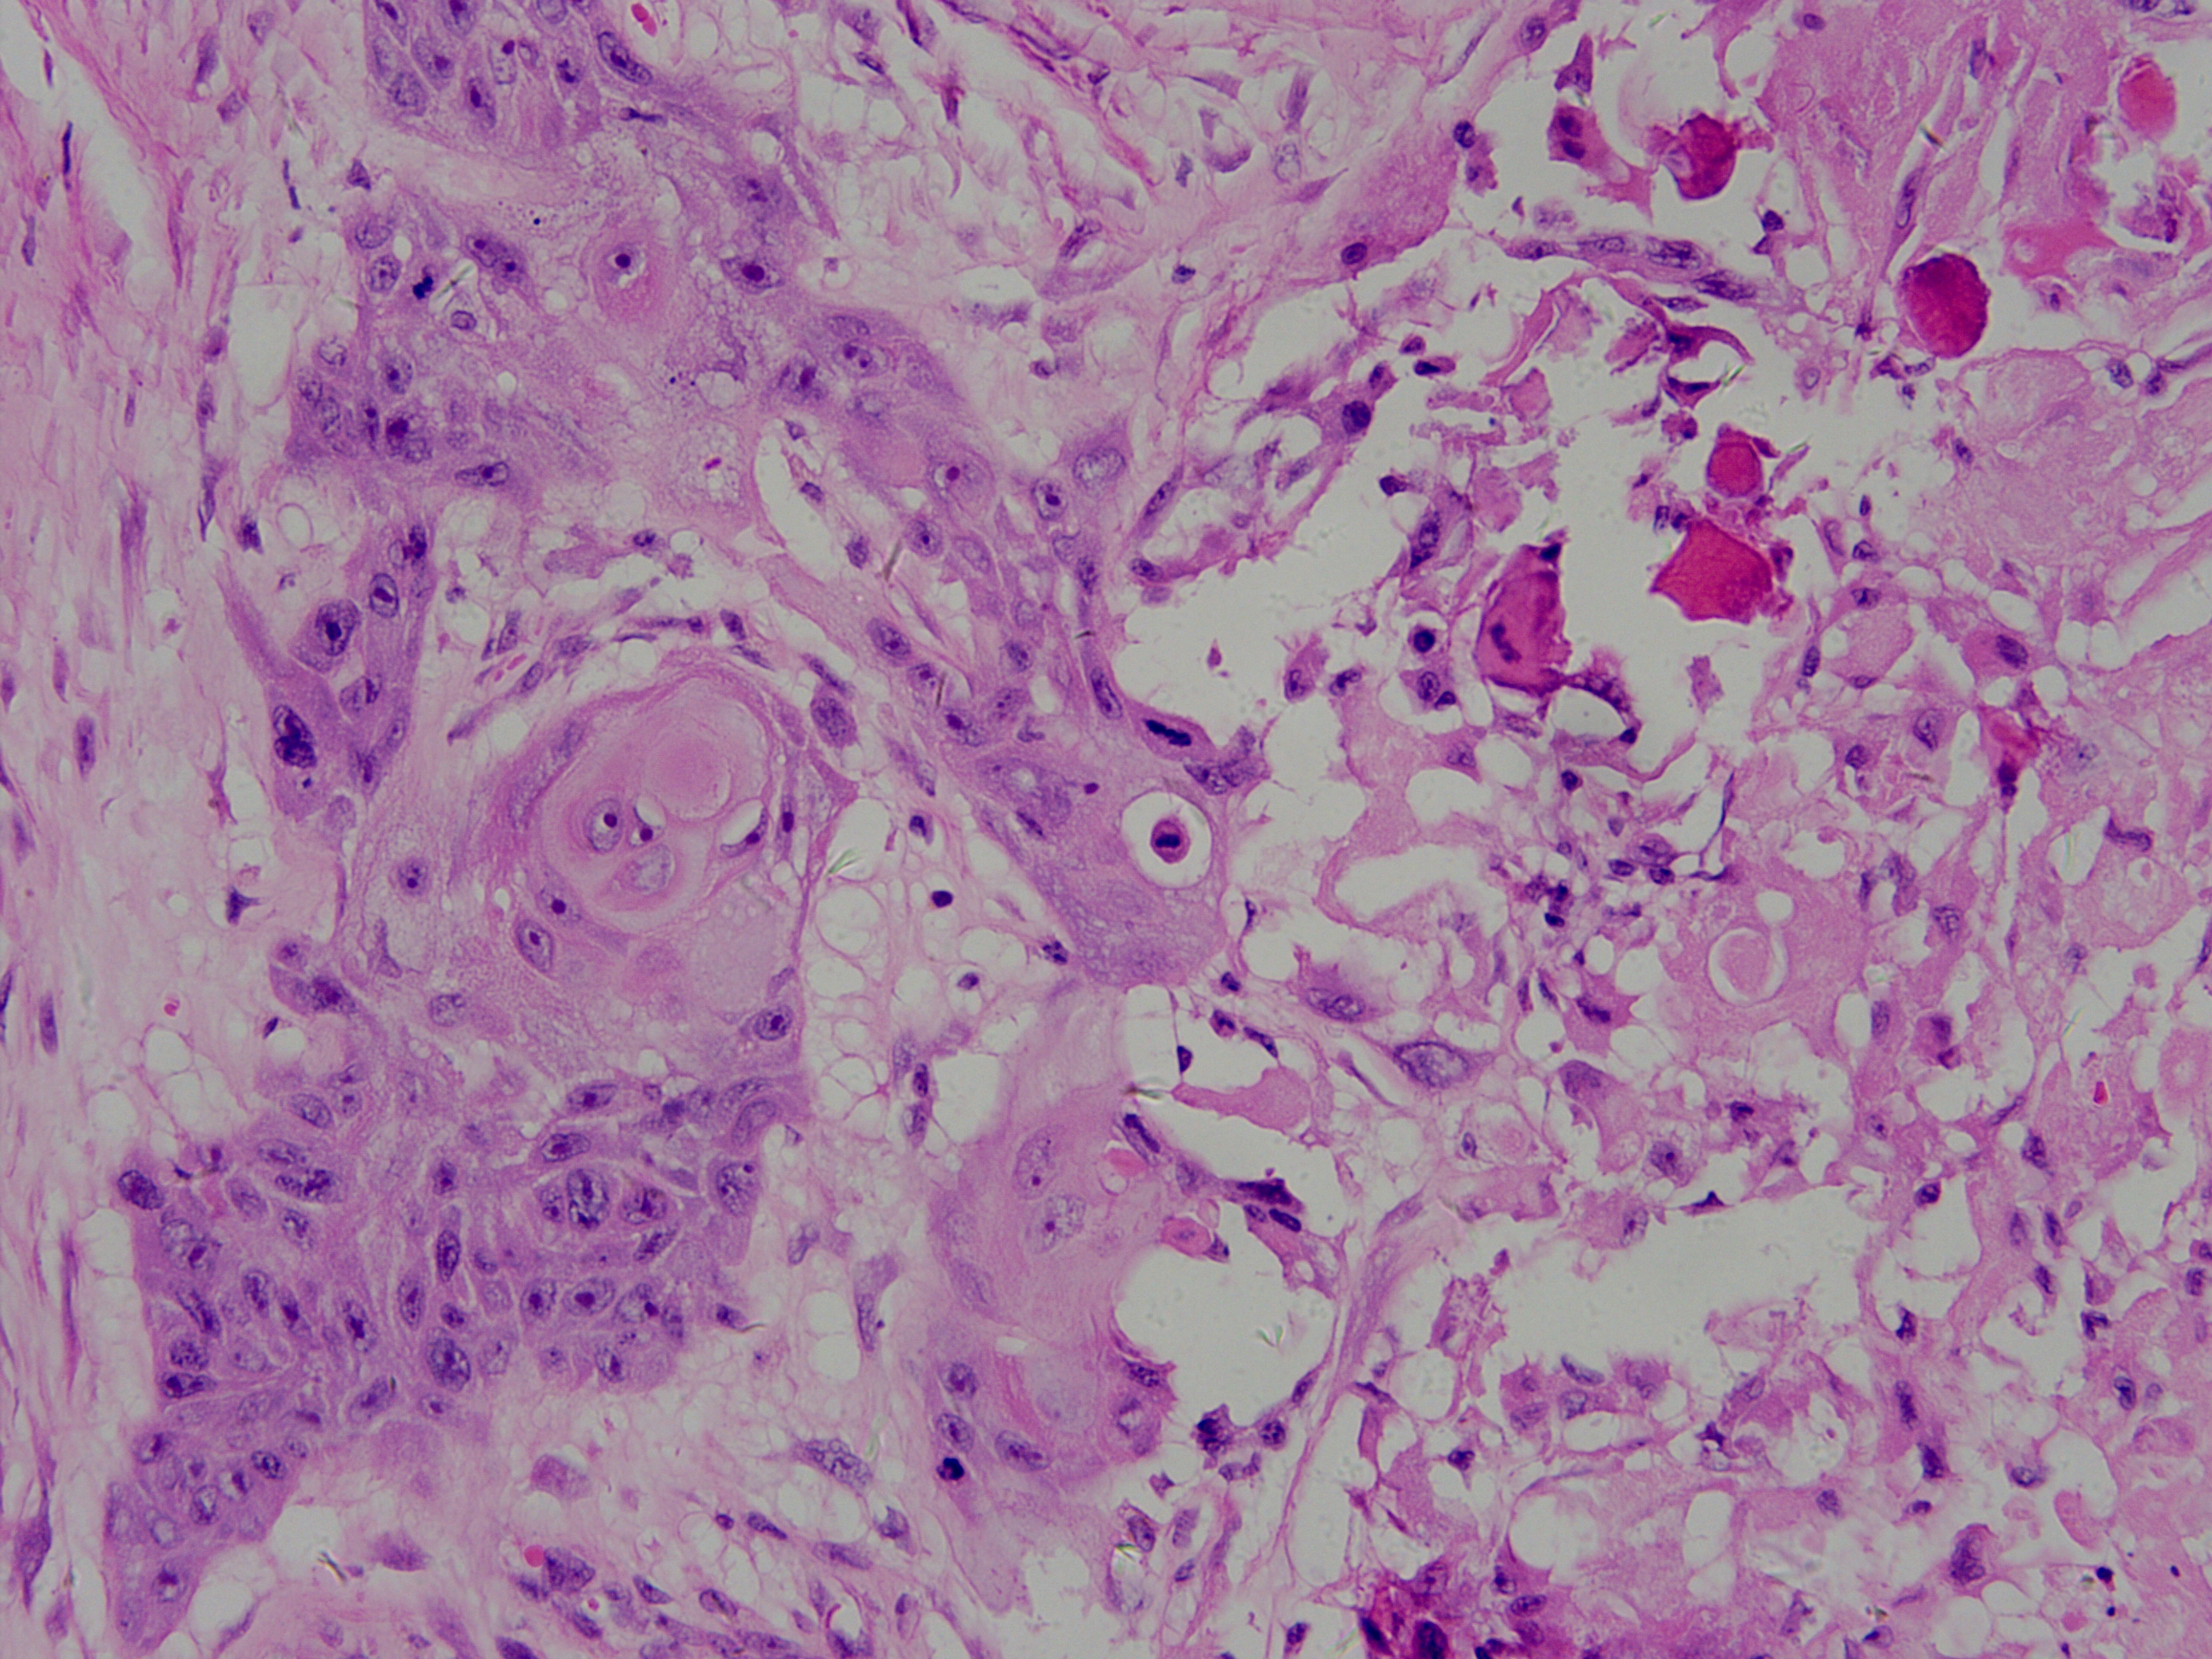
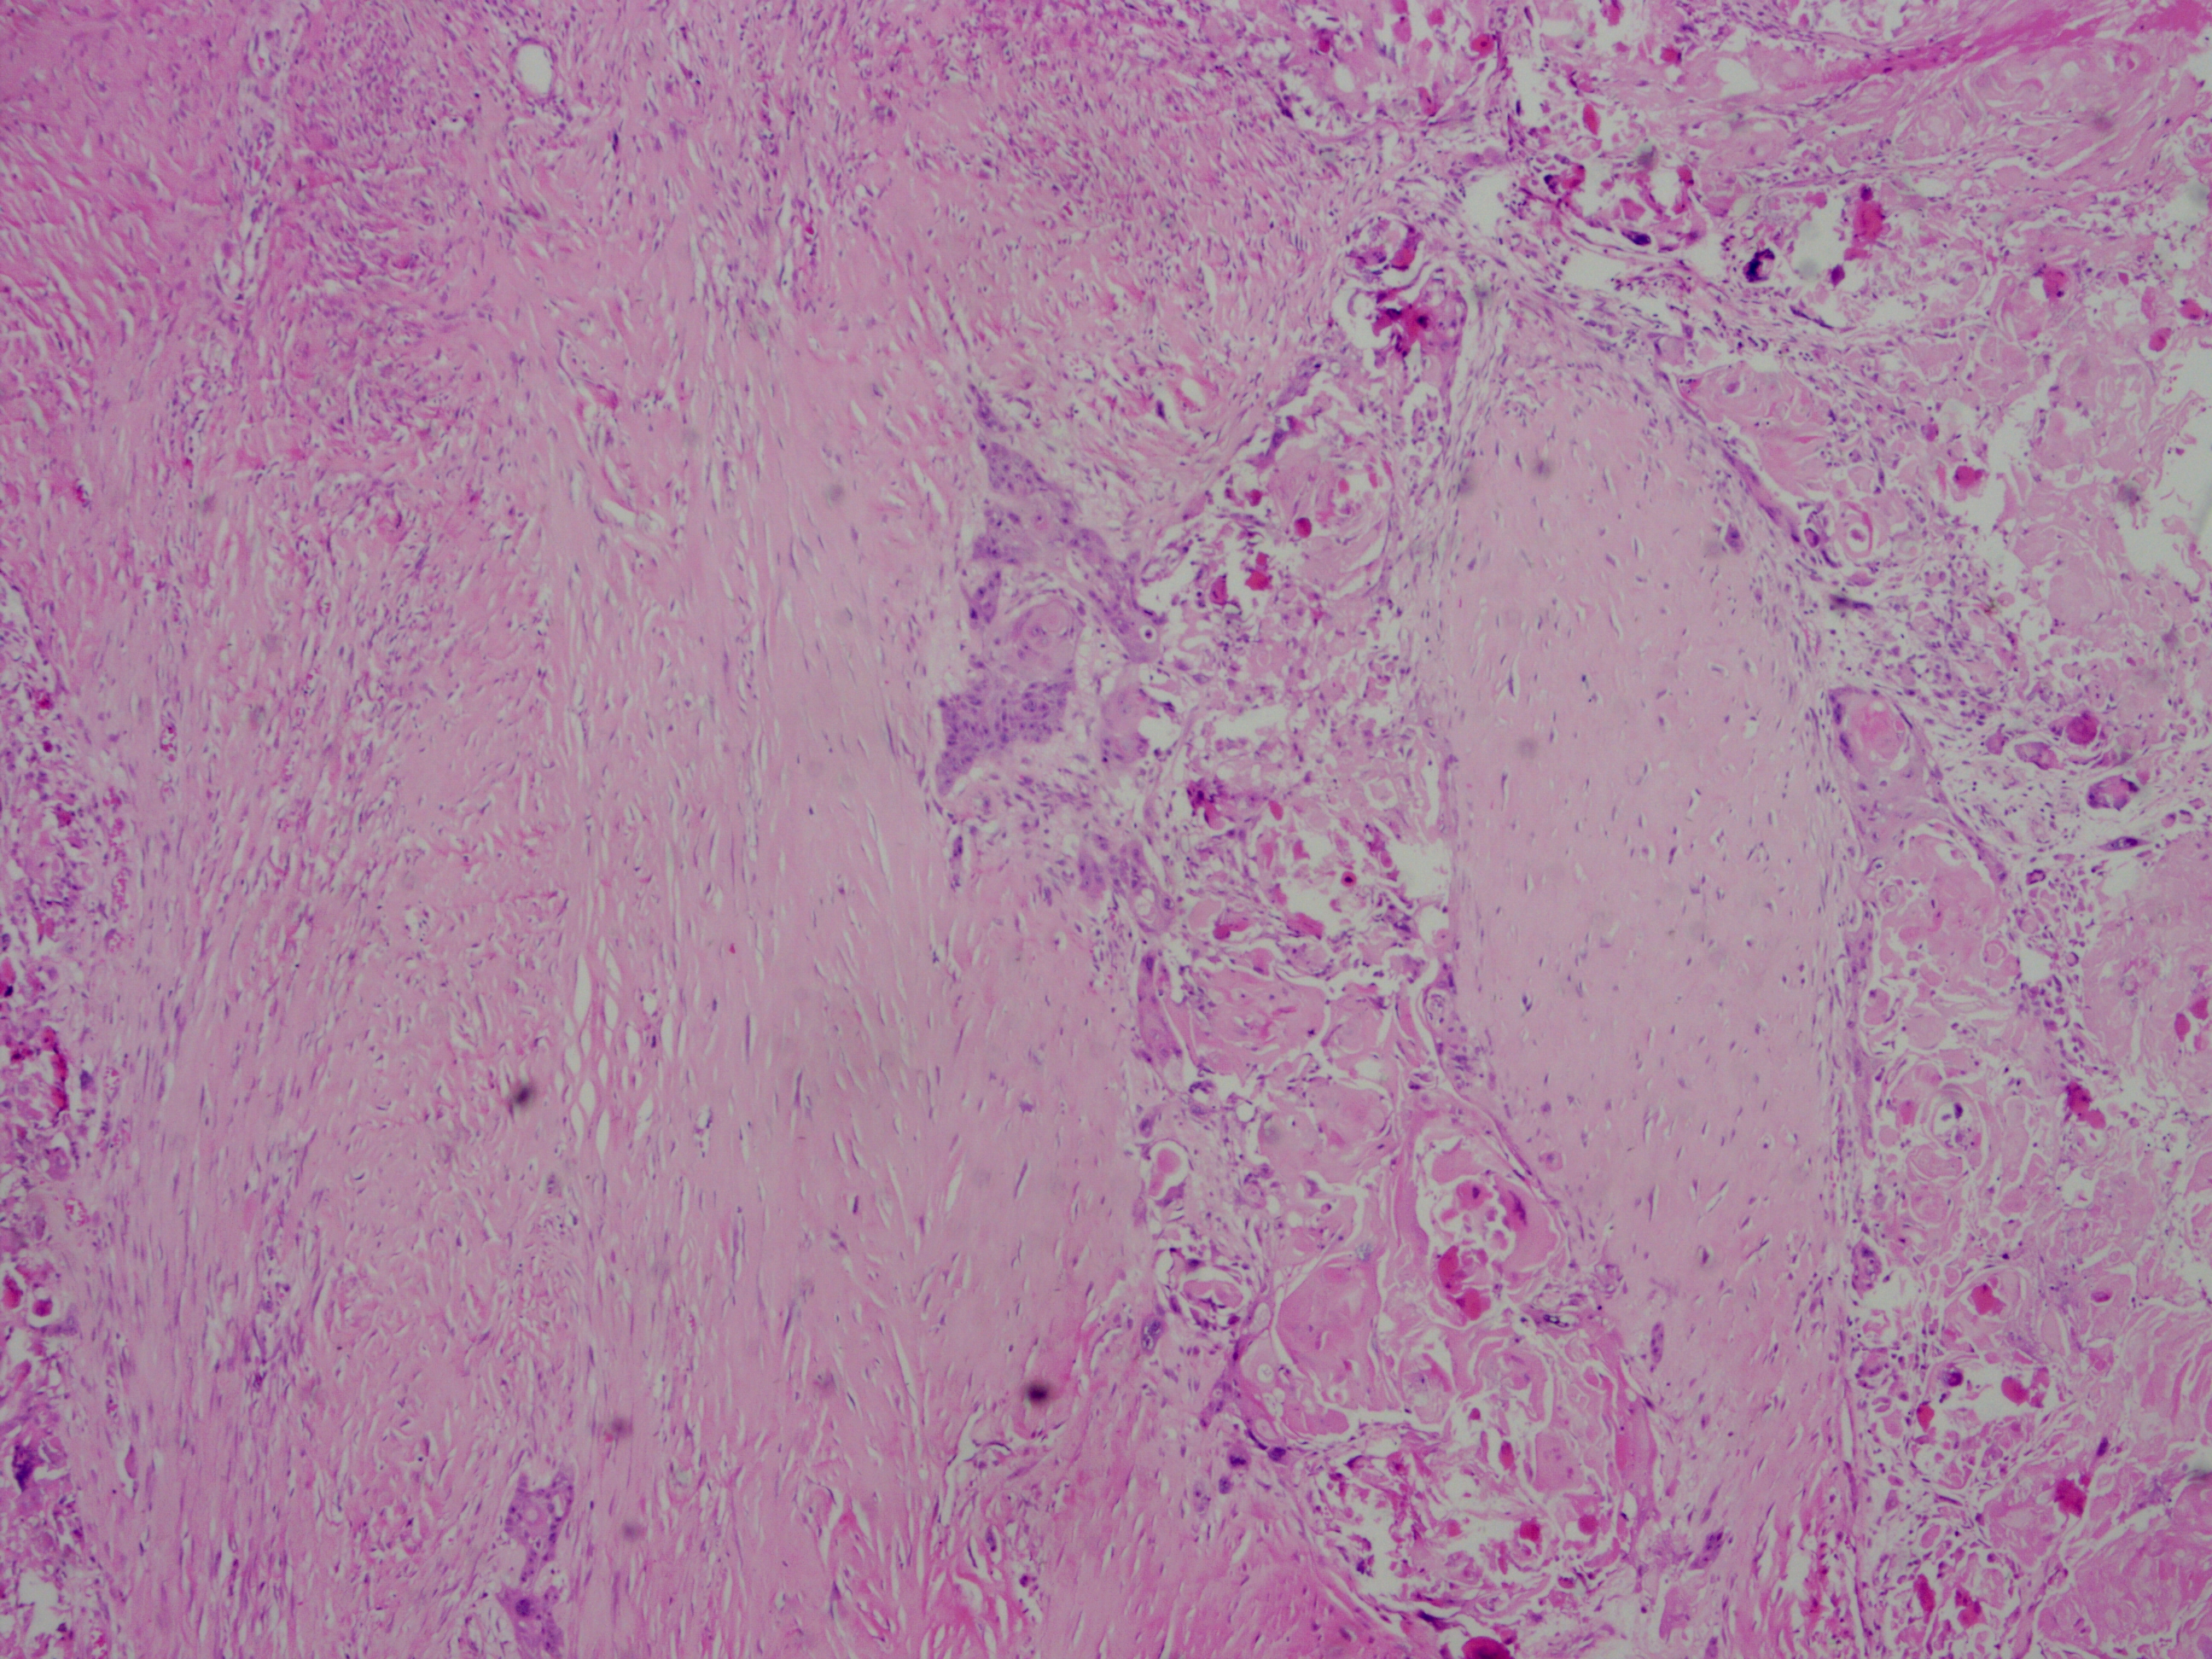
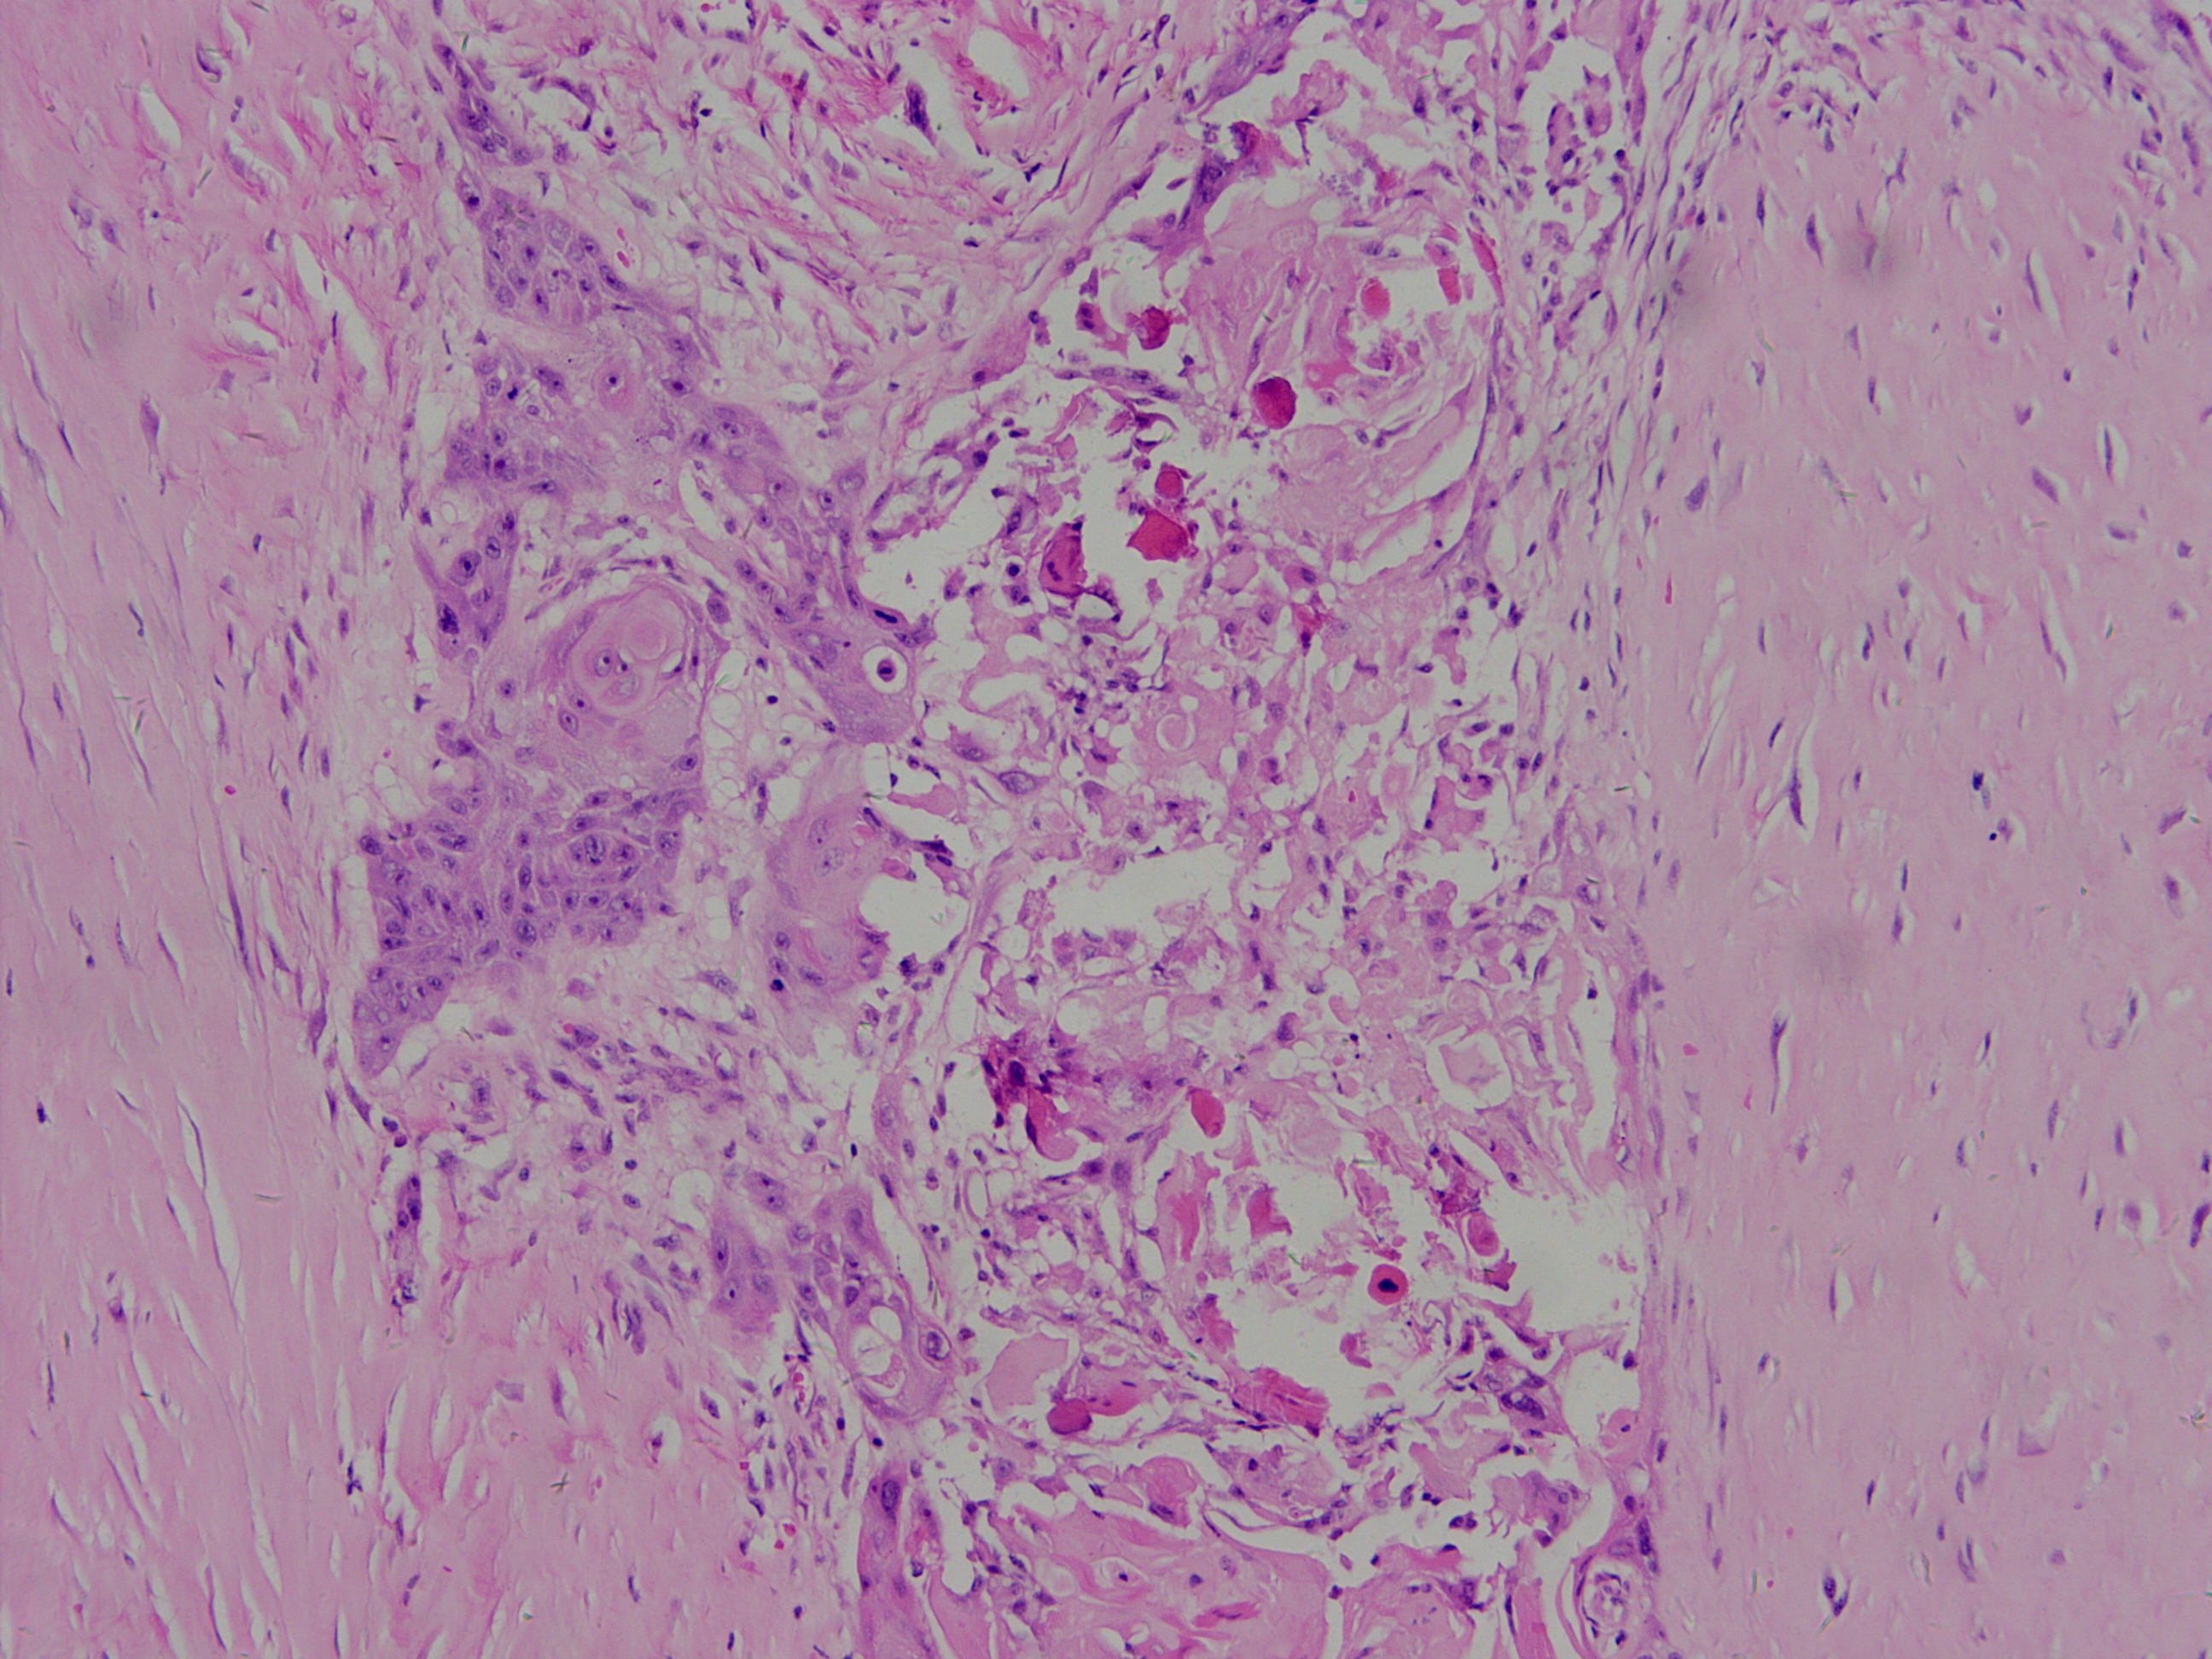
Formalin-fixed, paraffin-embedded tissue from the tongue, stained with H&E; three views of one area from the central part of the tumor with objectives of 20×, 4× and 10×, in that order.
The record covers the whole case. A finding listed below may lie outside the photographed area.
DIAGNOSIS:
Moderately differentiated oral squamous cell carcinoma.
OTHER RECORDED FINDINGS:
No evidence of intravascular tumor emboli, perineural invasion or metastasis to head and neck lymph nodes is recorded. The record gives the resection margin as negative.